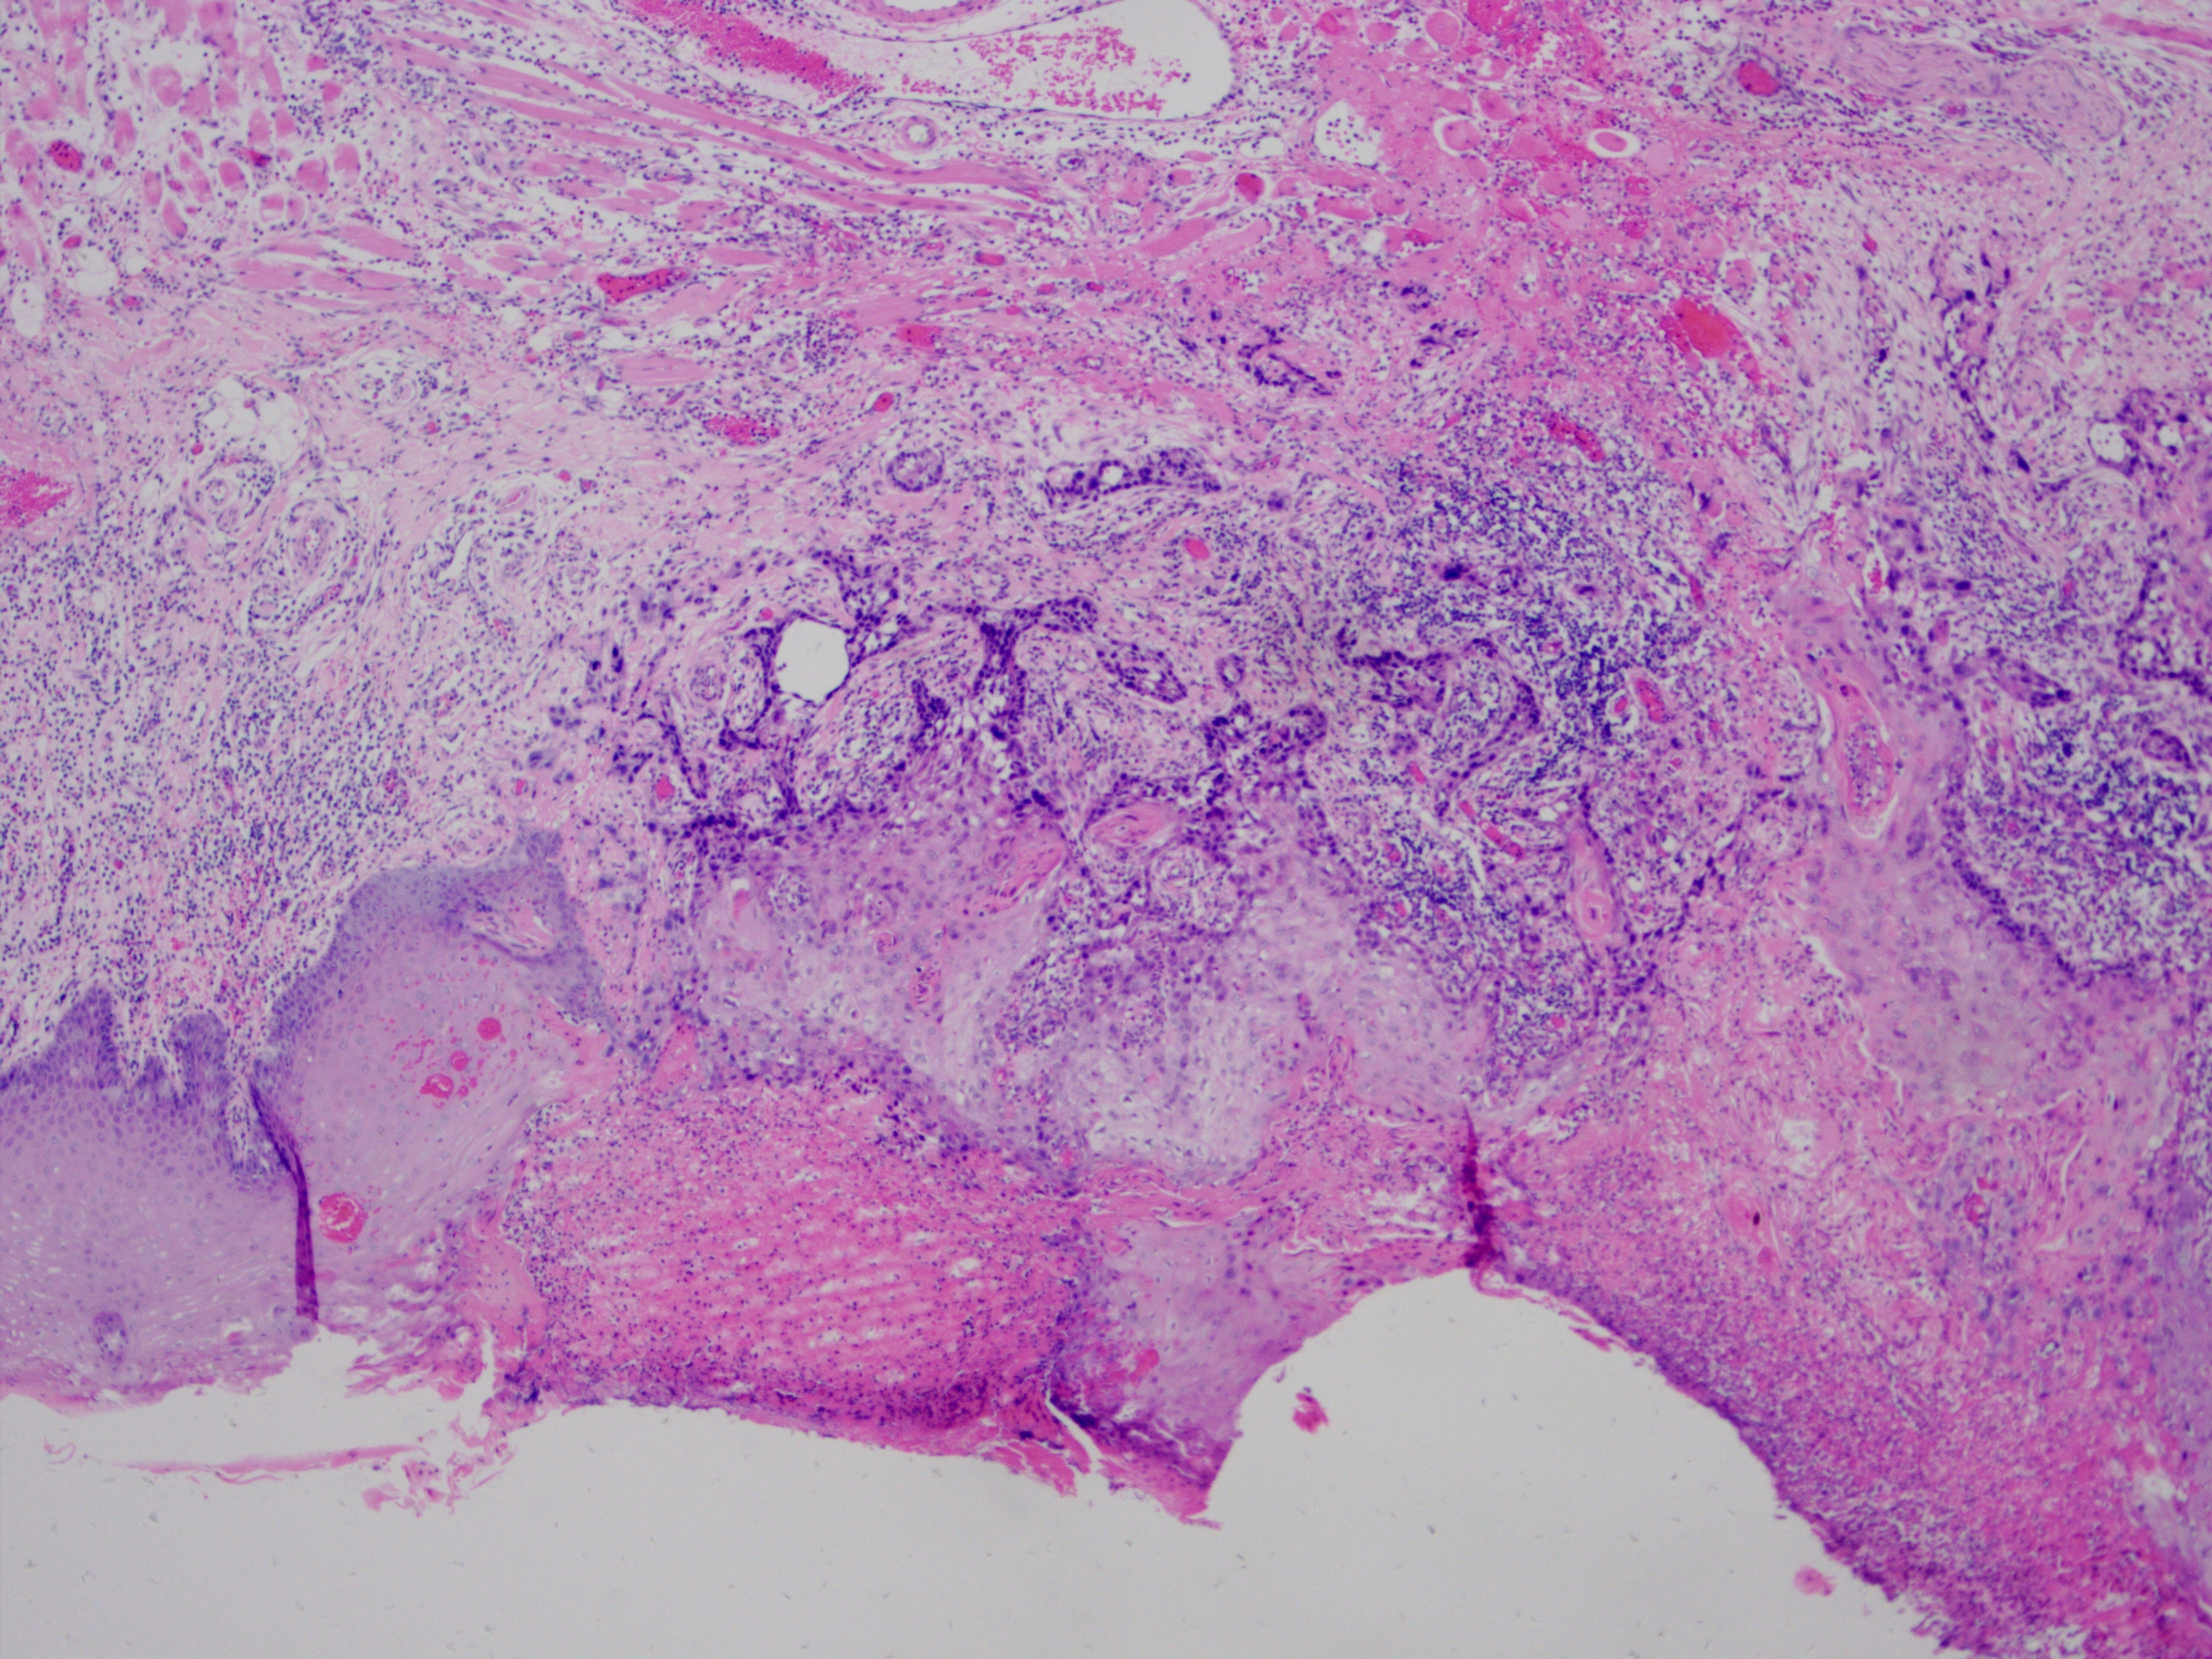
Above: 4× objective.
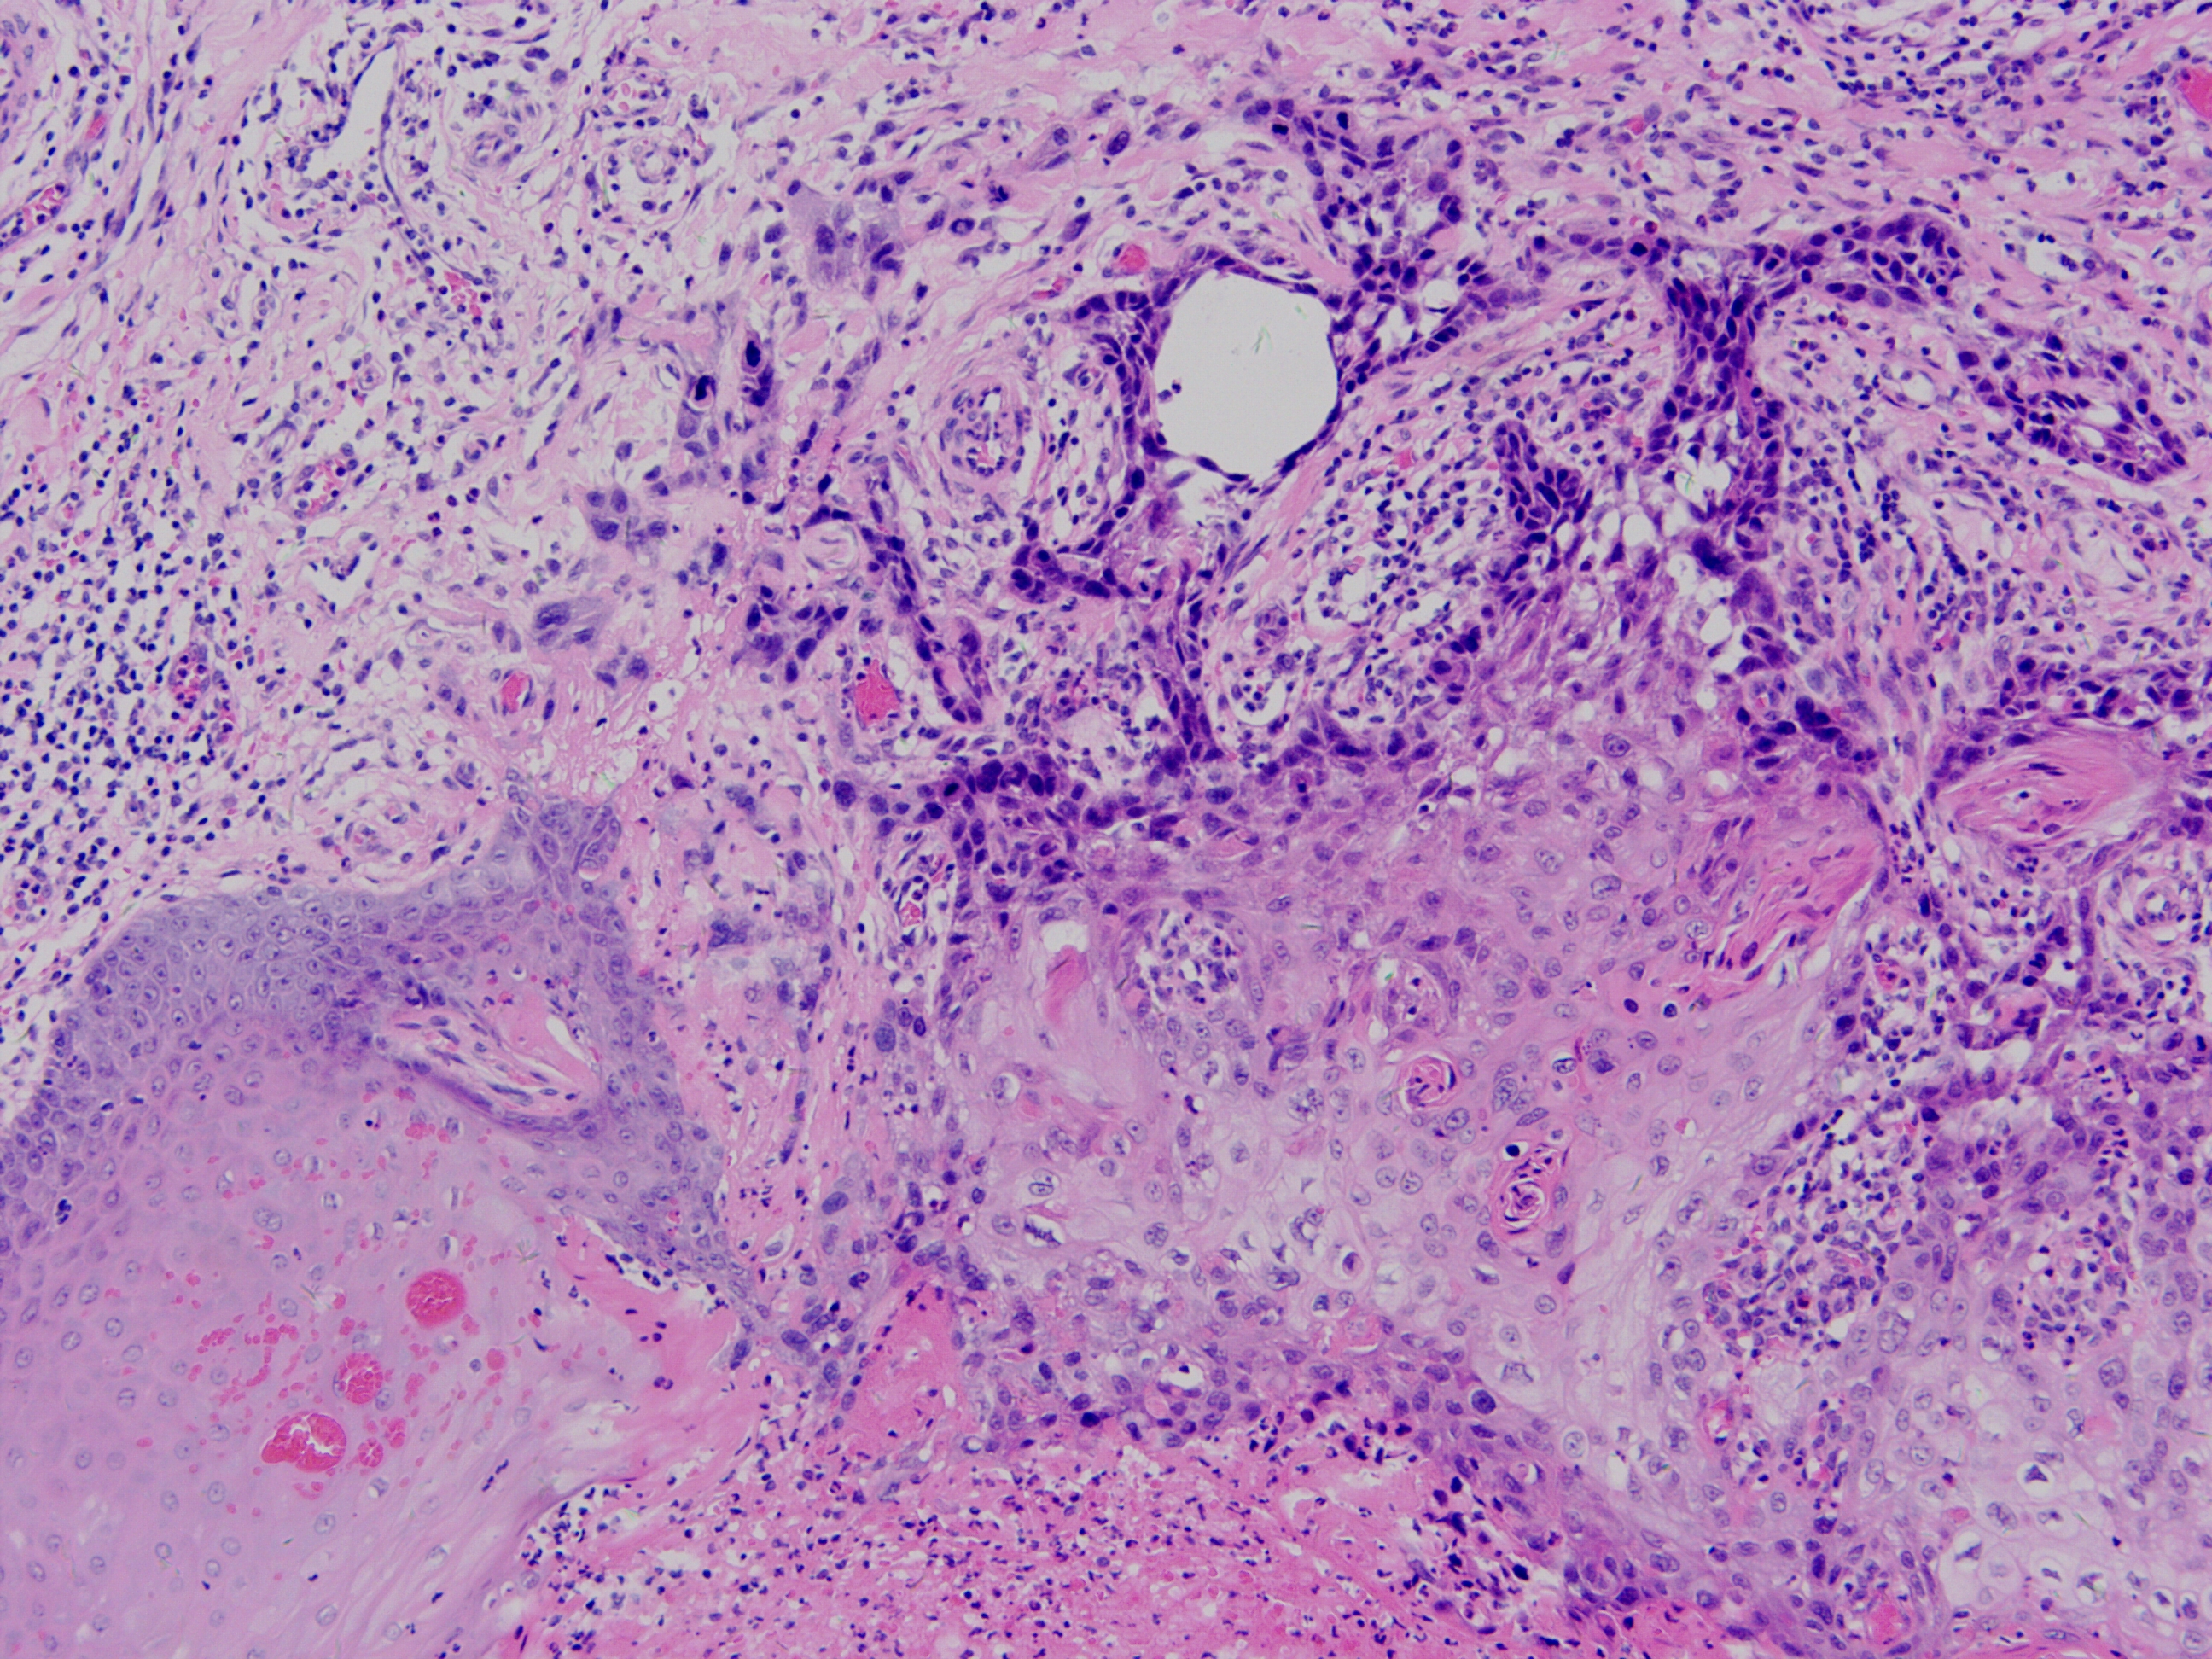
Above: 10× objective.
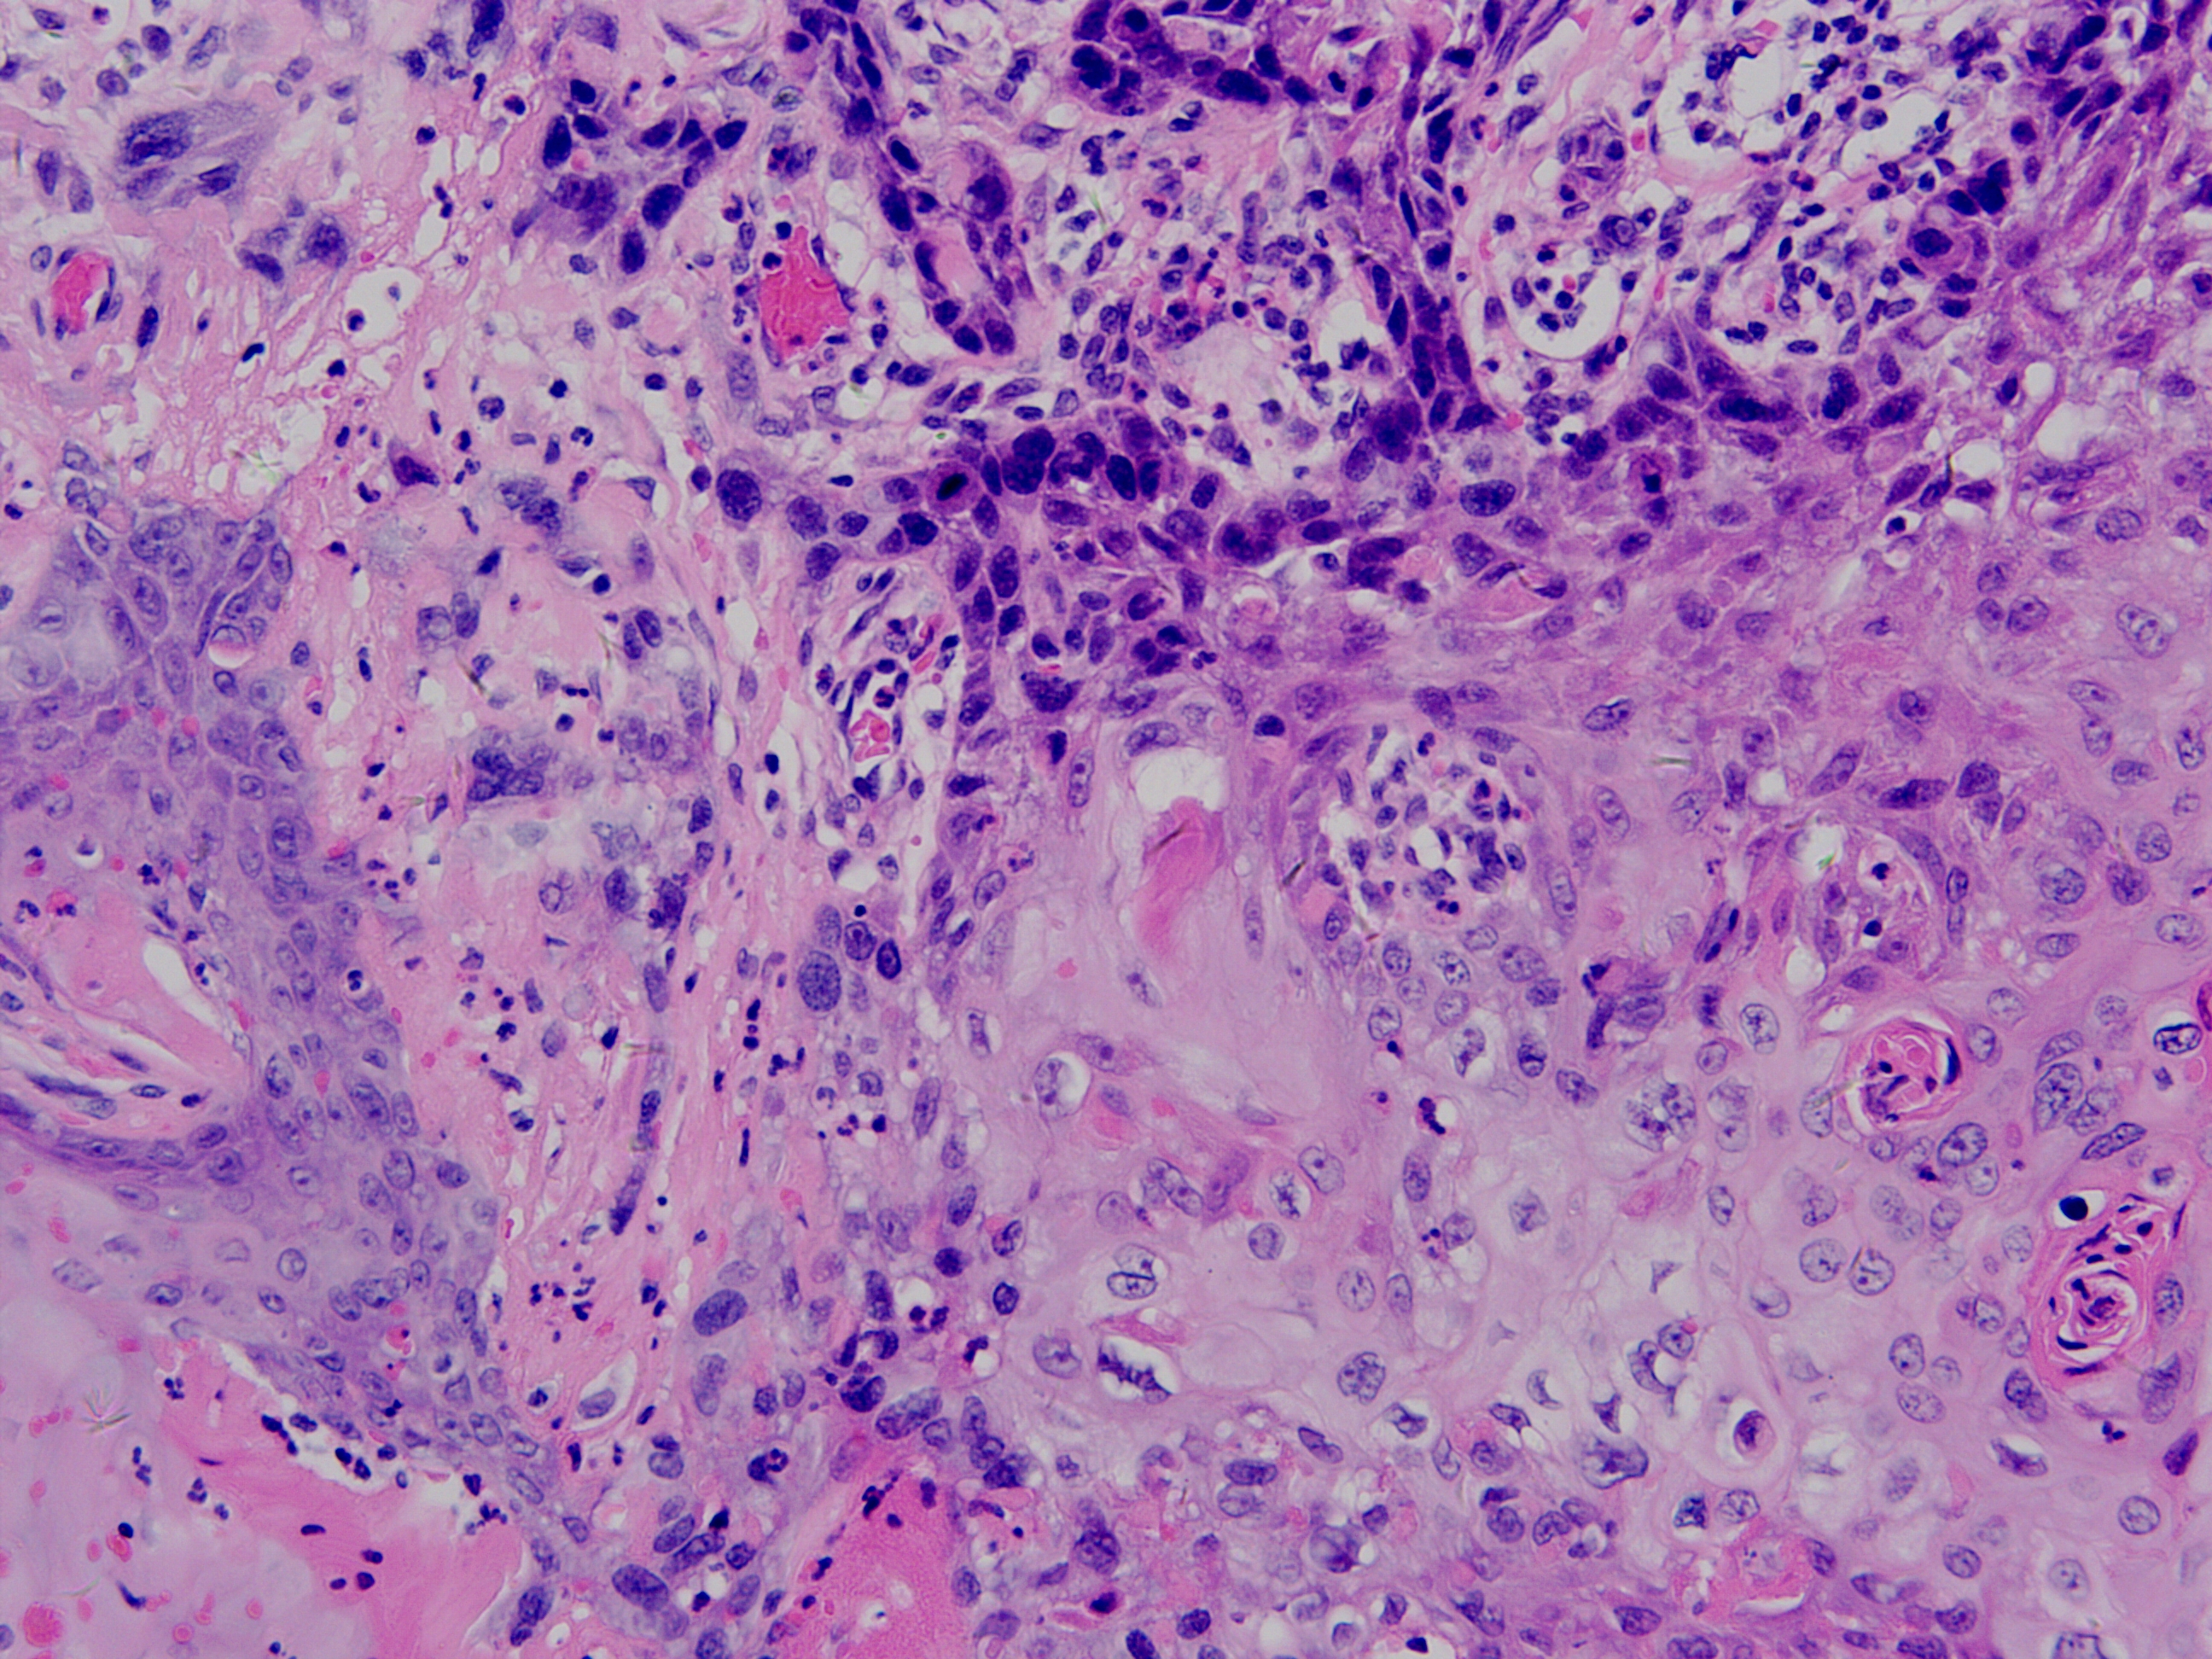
Above: 20× objective.
H&E-stained tissue from a patient who had surgery for a lesion of the tongue. The photos show the lesion.
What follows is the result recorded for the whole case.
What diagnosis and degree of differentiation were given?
Squamous cell carcinoma, moderately differentiated.